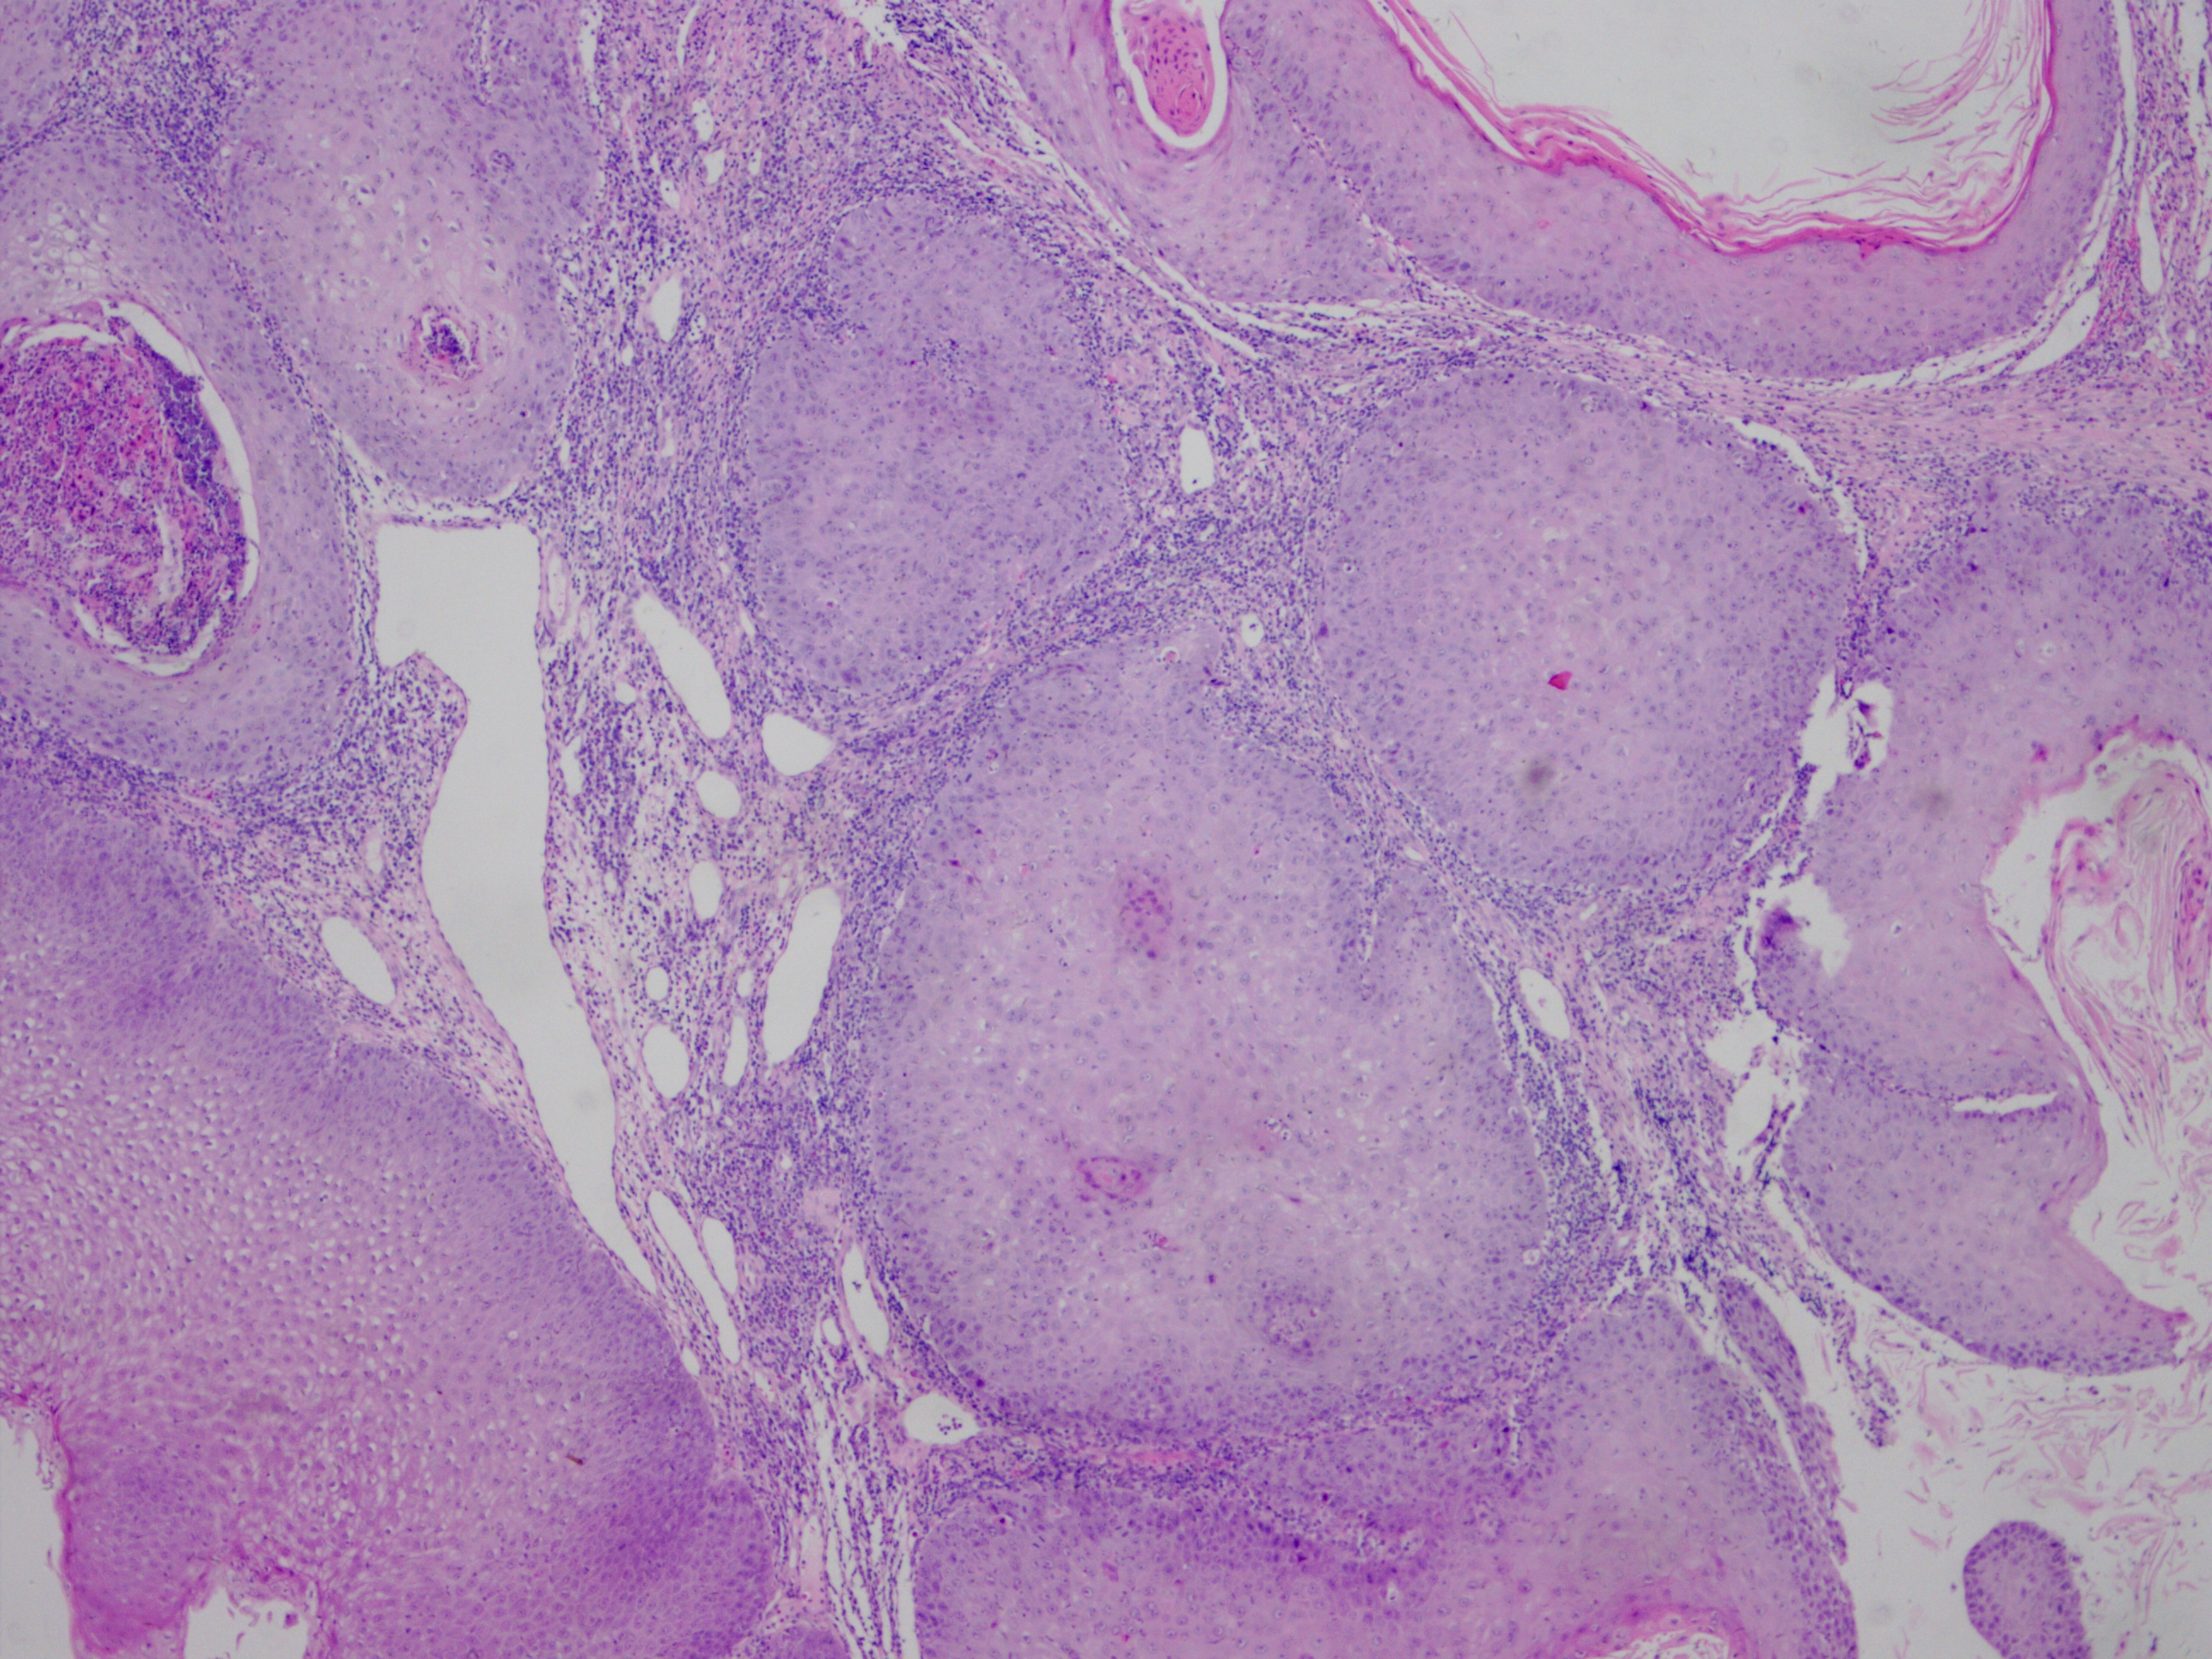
Figure 1. H&E, 4× objective.
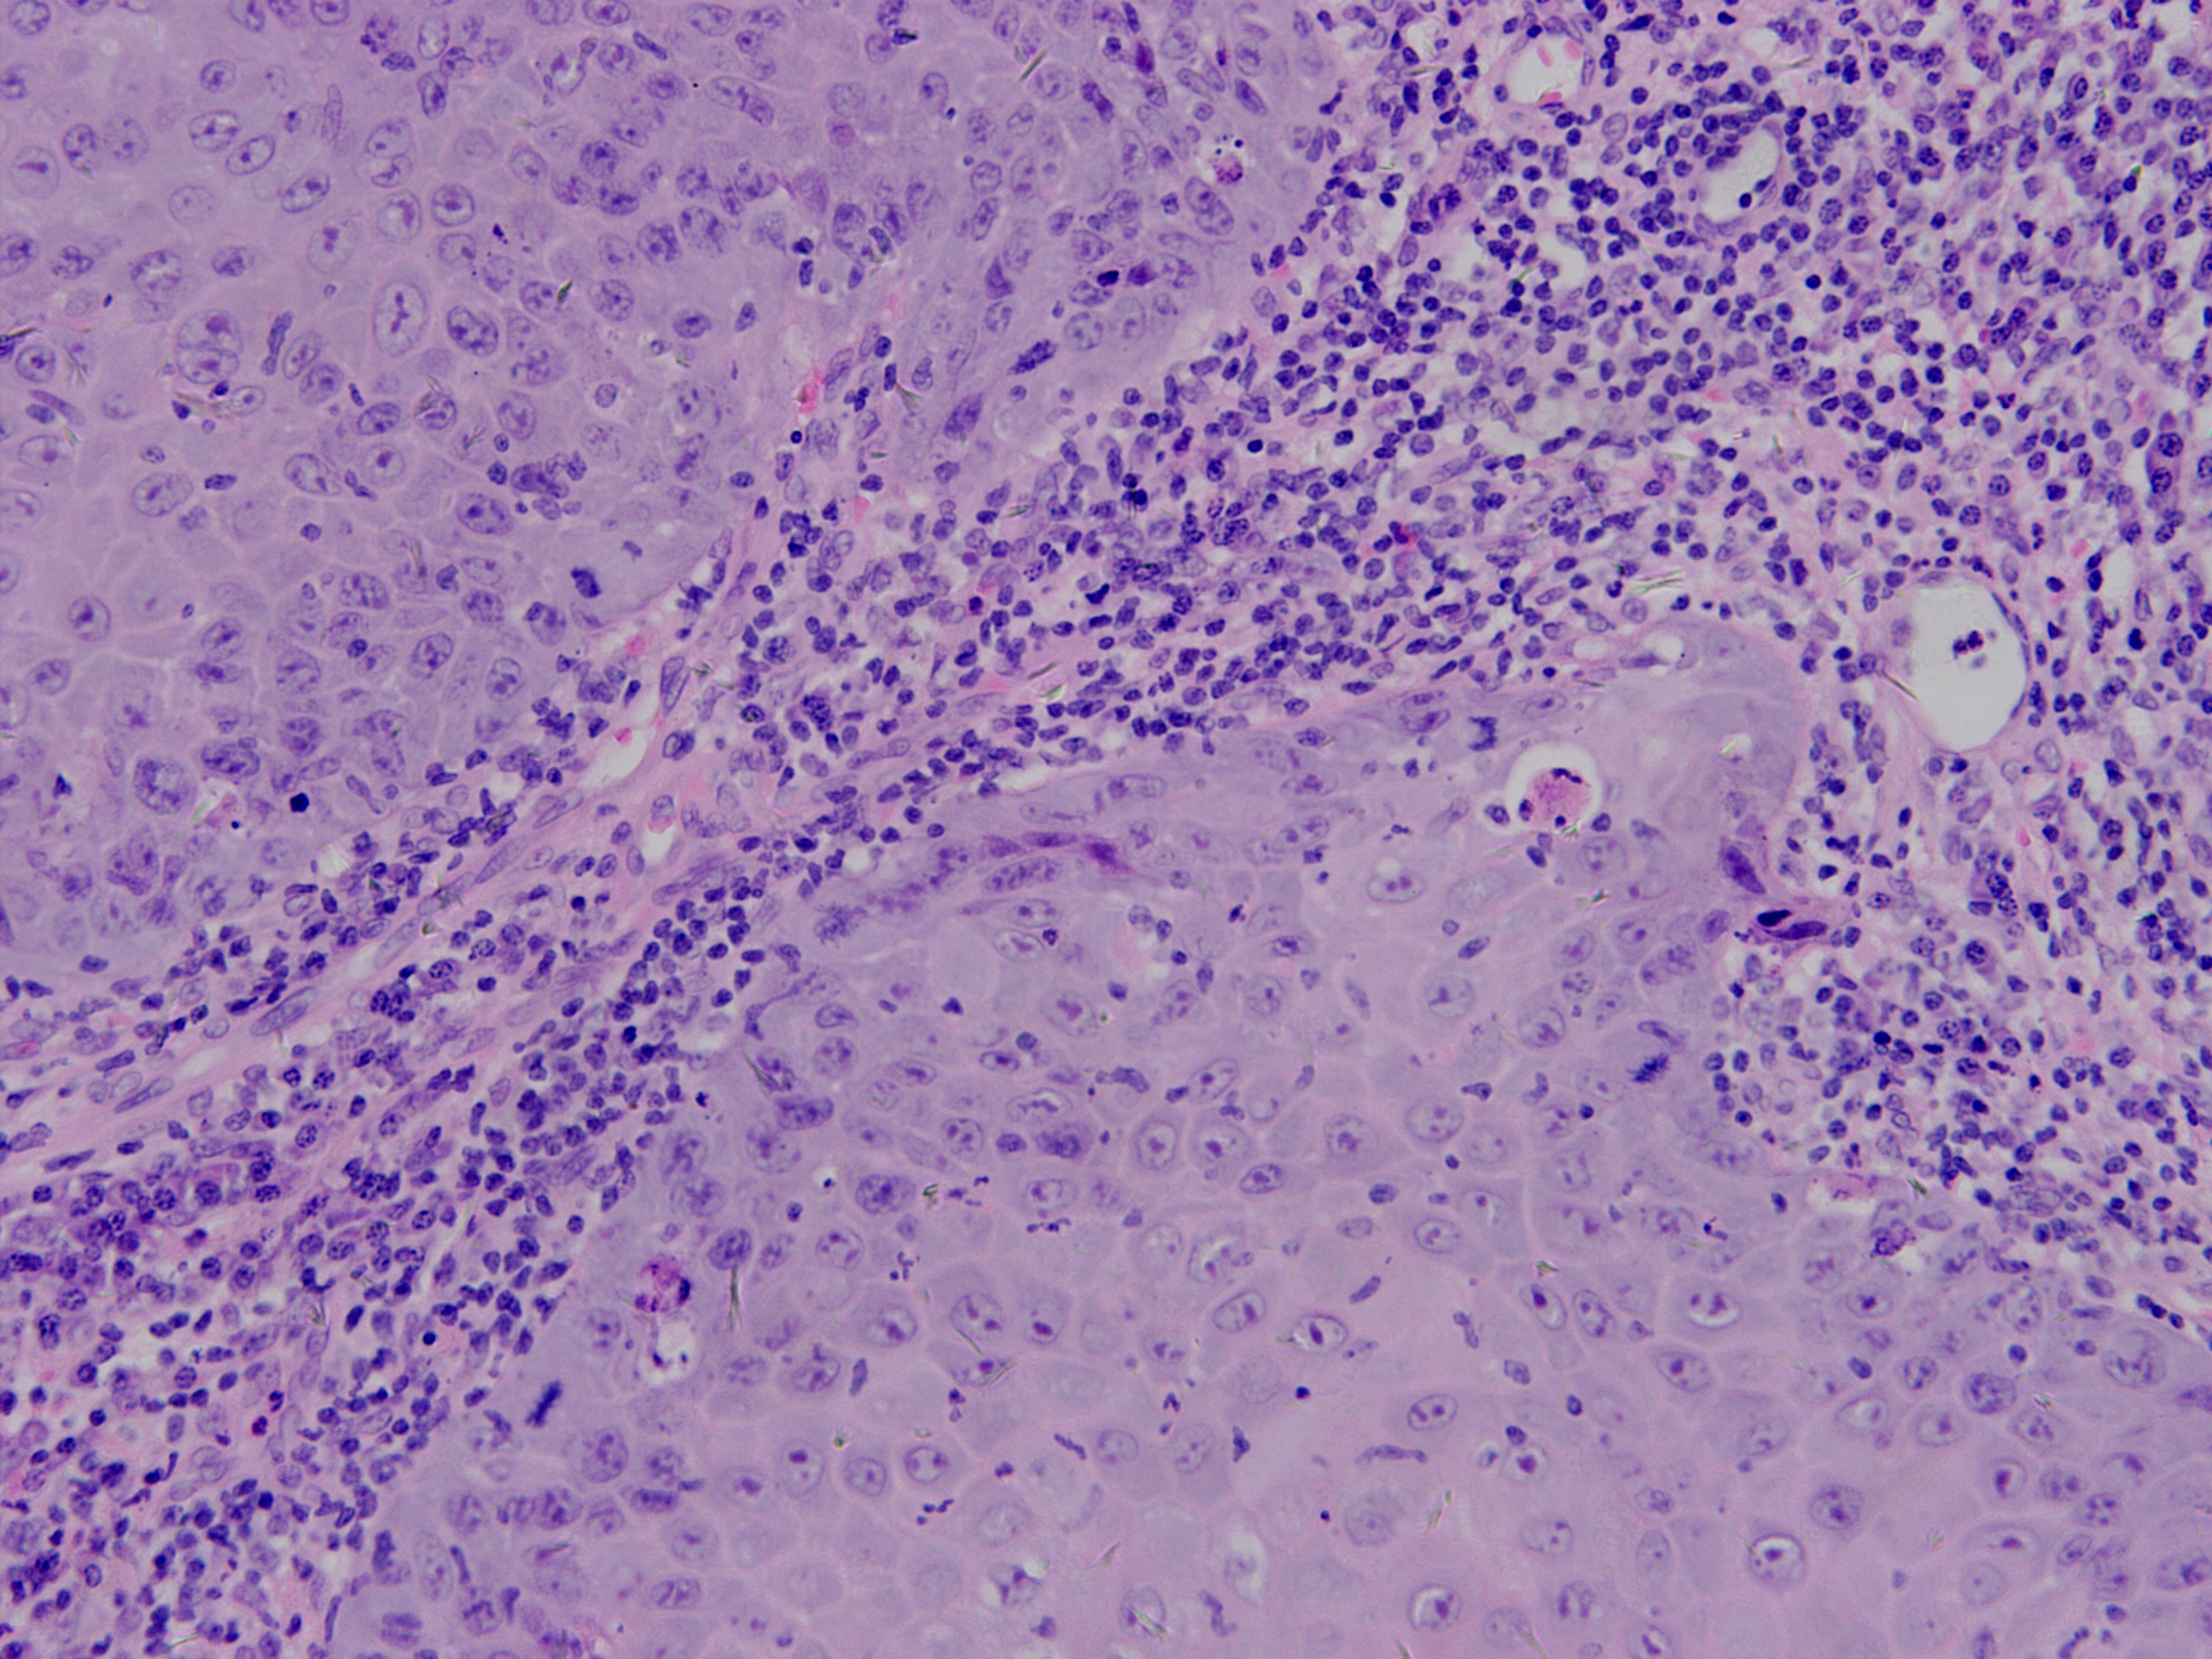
Figure 2. H&E, 20× objective.
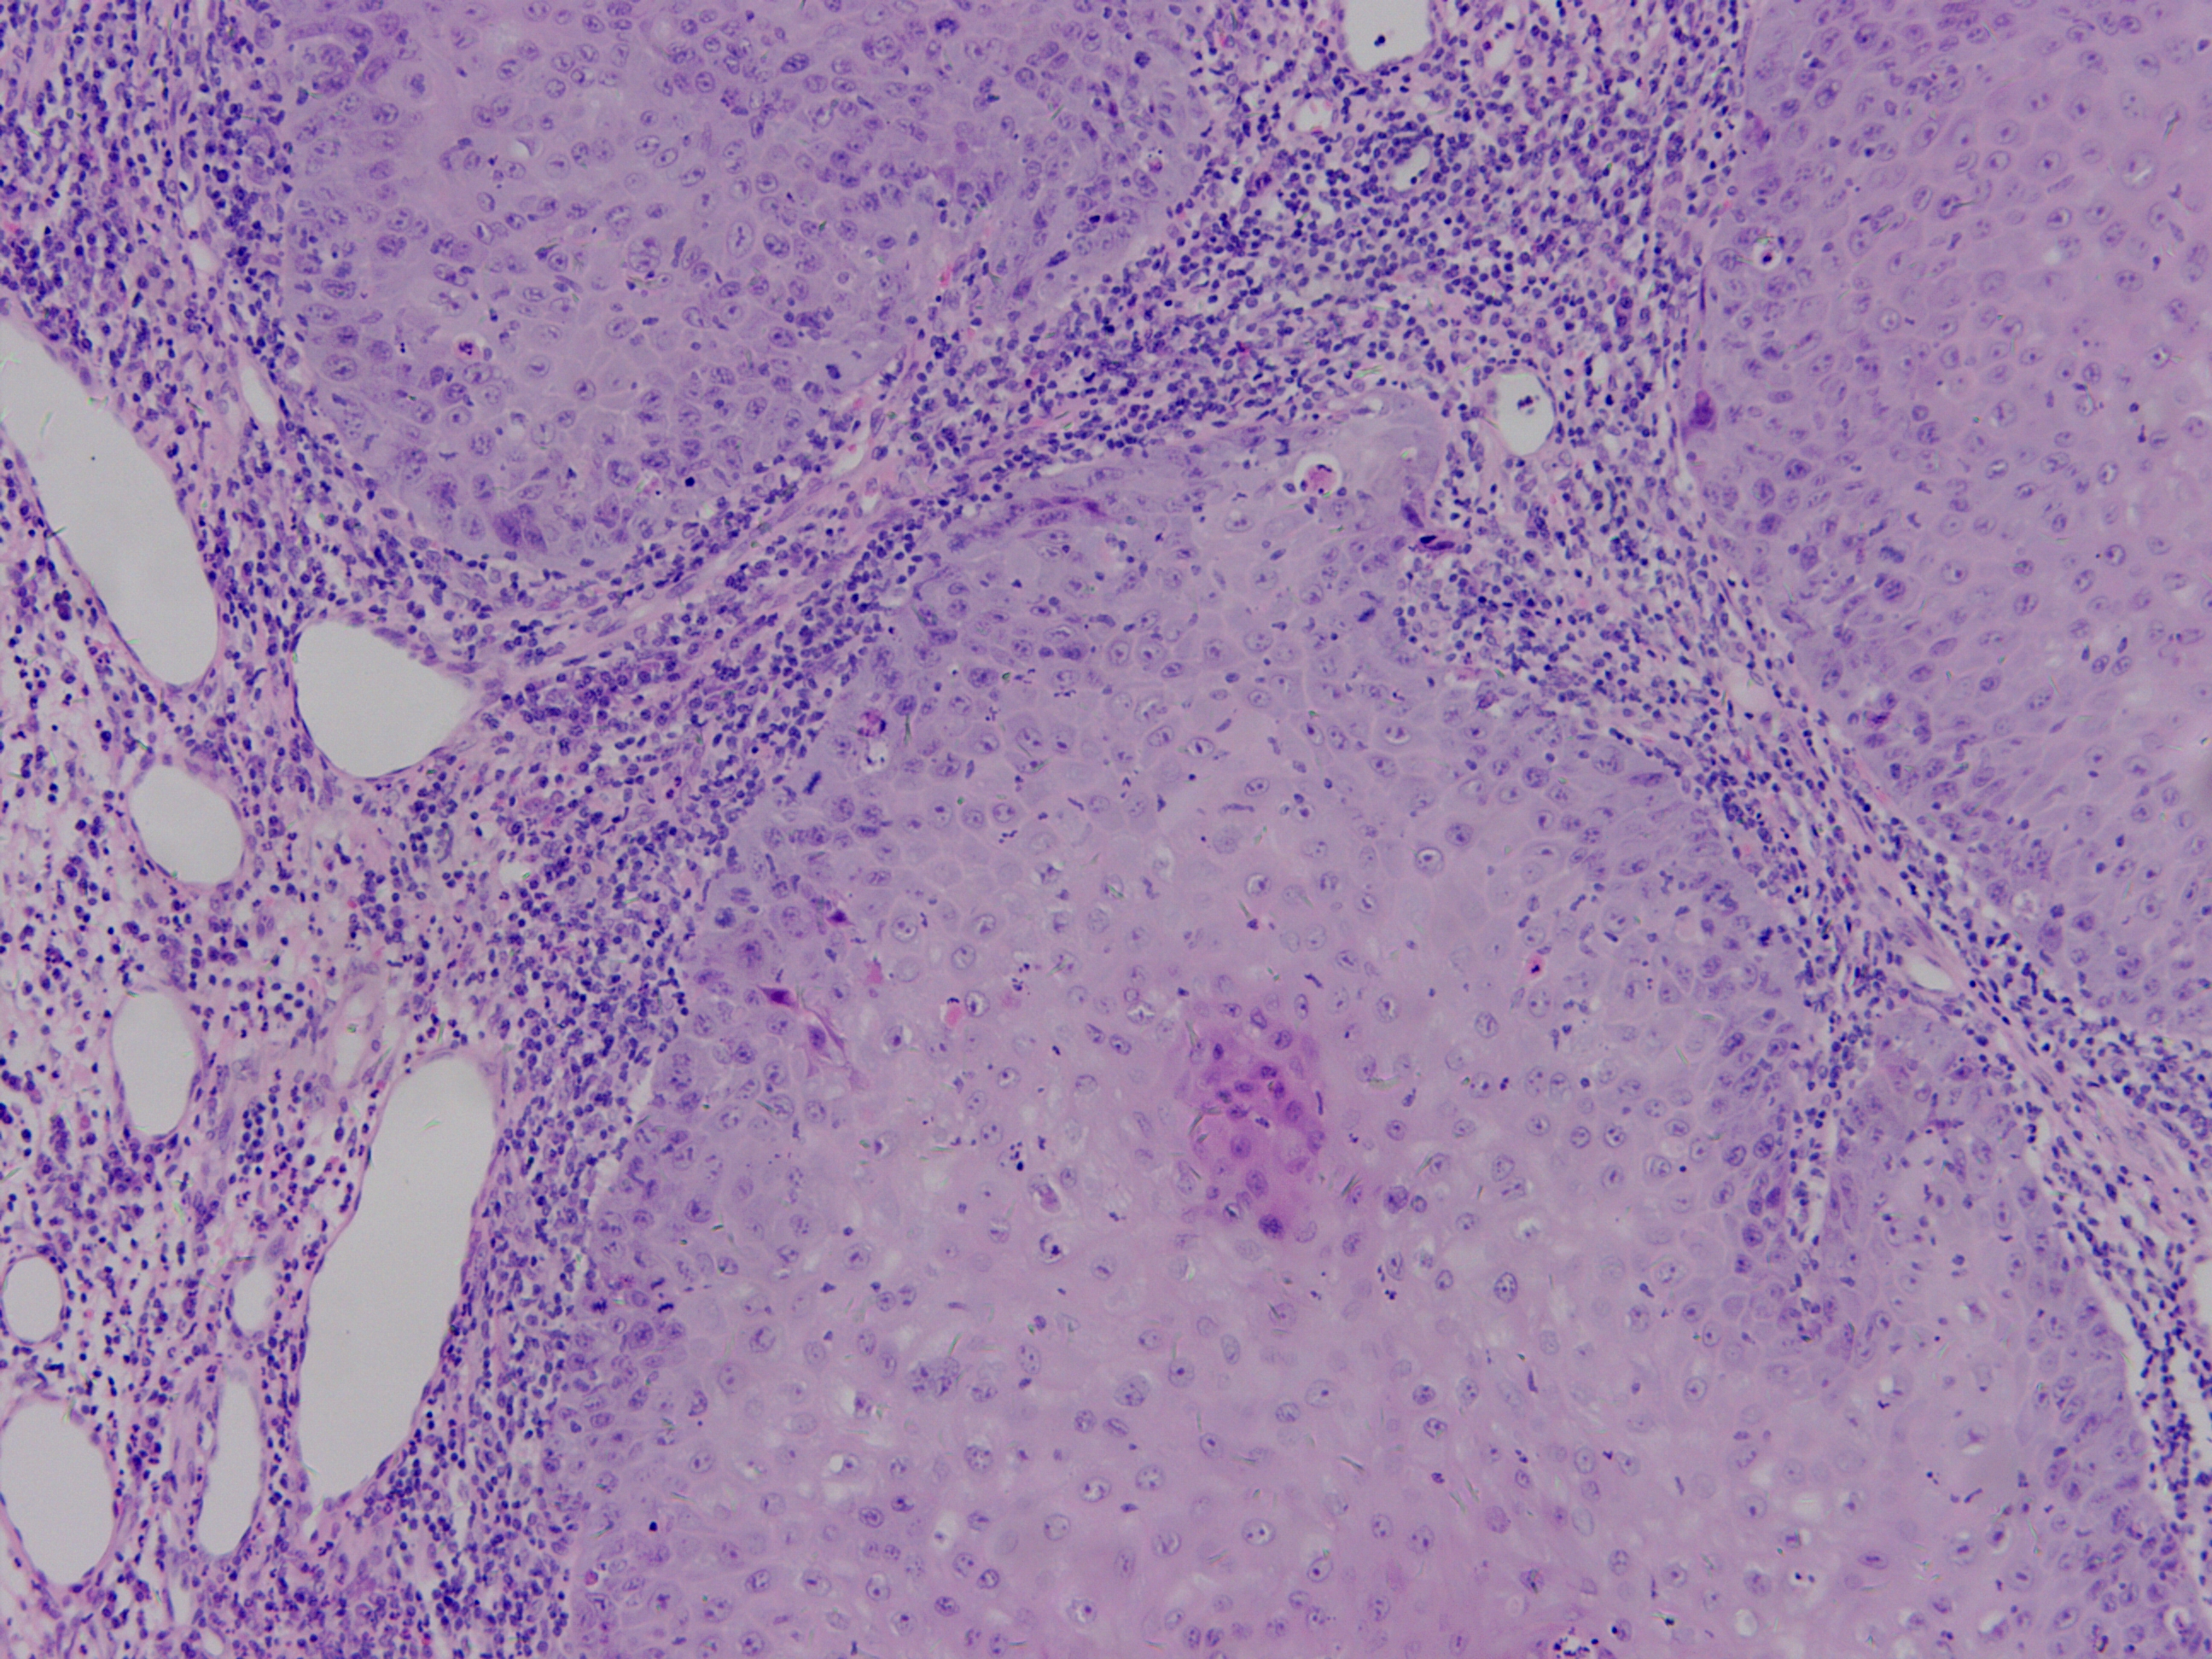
Figure 3. H&E, 10× objective.
Formalin-fixed, paraffin-embedded tissue from the tongue, stained with H&E; three views of one area from the core of the tumor.
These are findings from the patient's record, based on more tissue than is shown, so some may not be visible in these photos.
Pathology gave a diagnosis of well differentiated oral squamous cell carcinoma. No evidence of perineural invasion (PNI) or vascular invasion is recorded. The resection margin was clear of tumor.